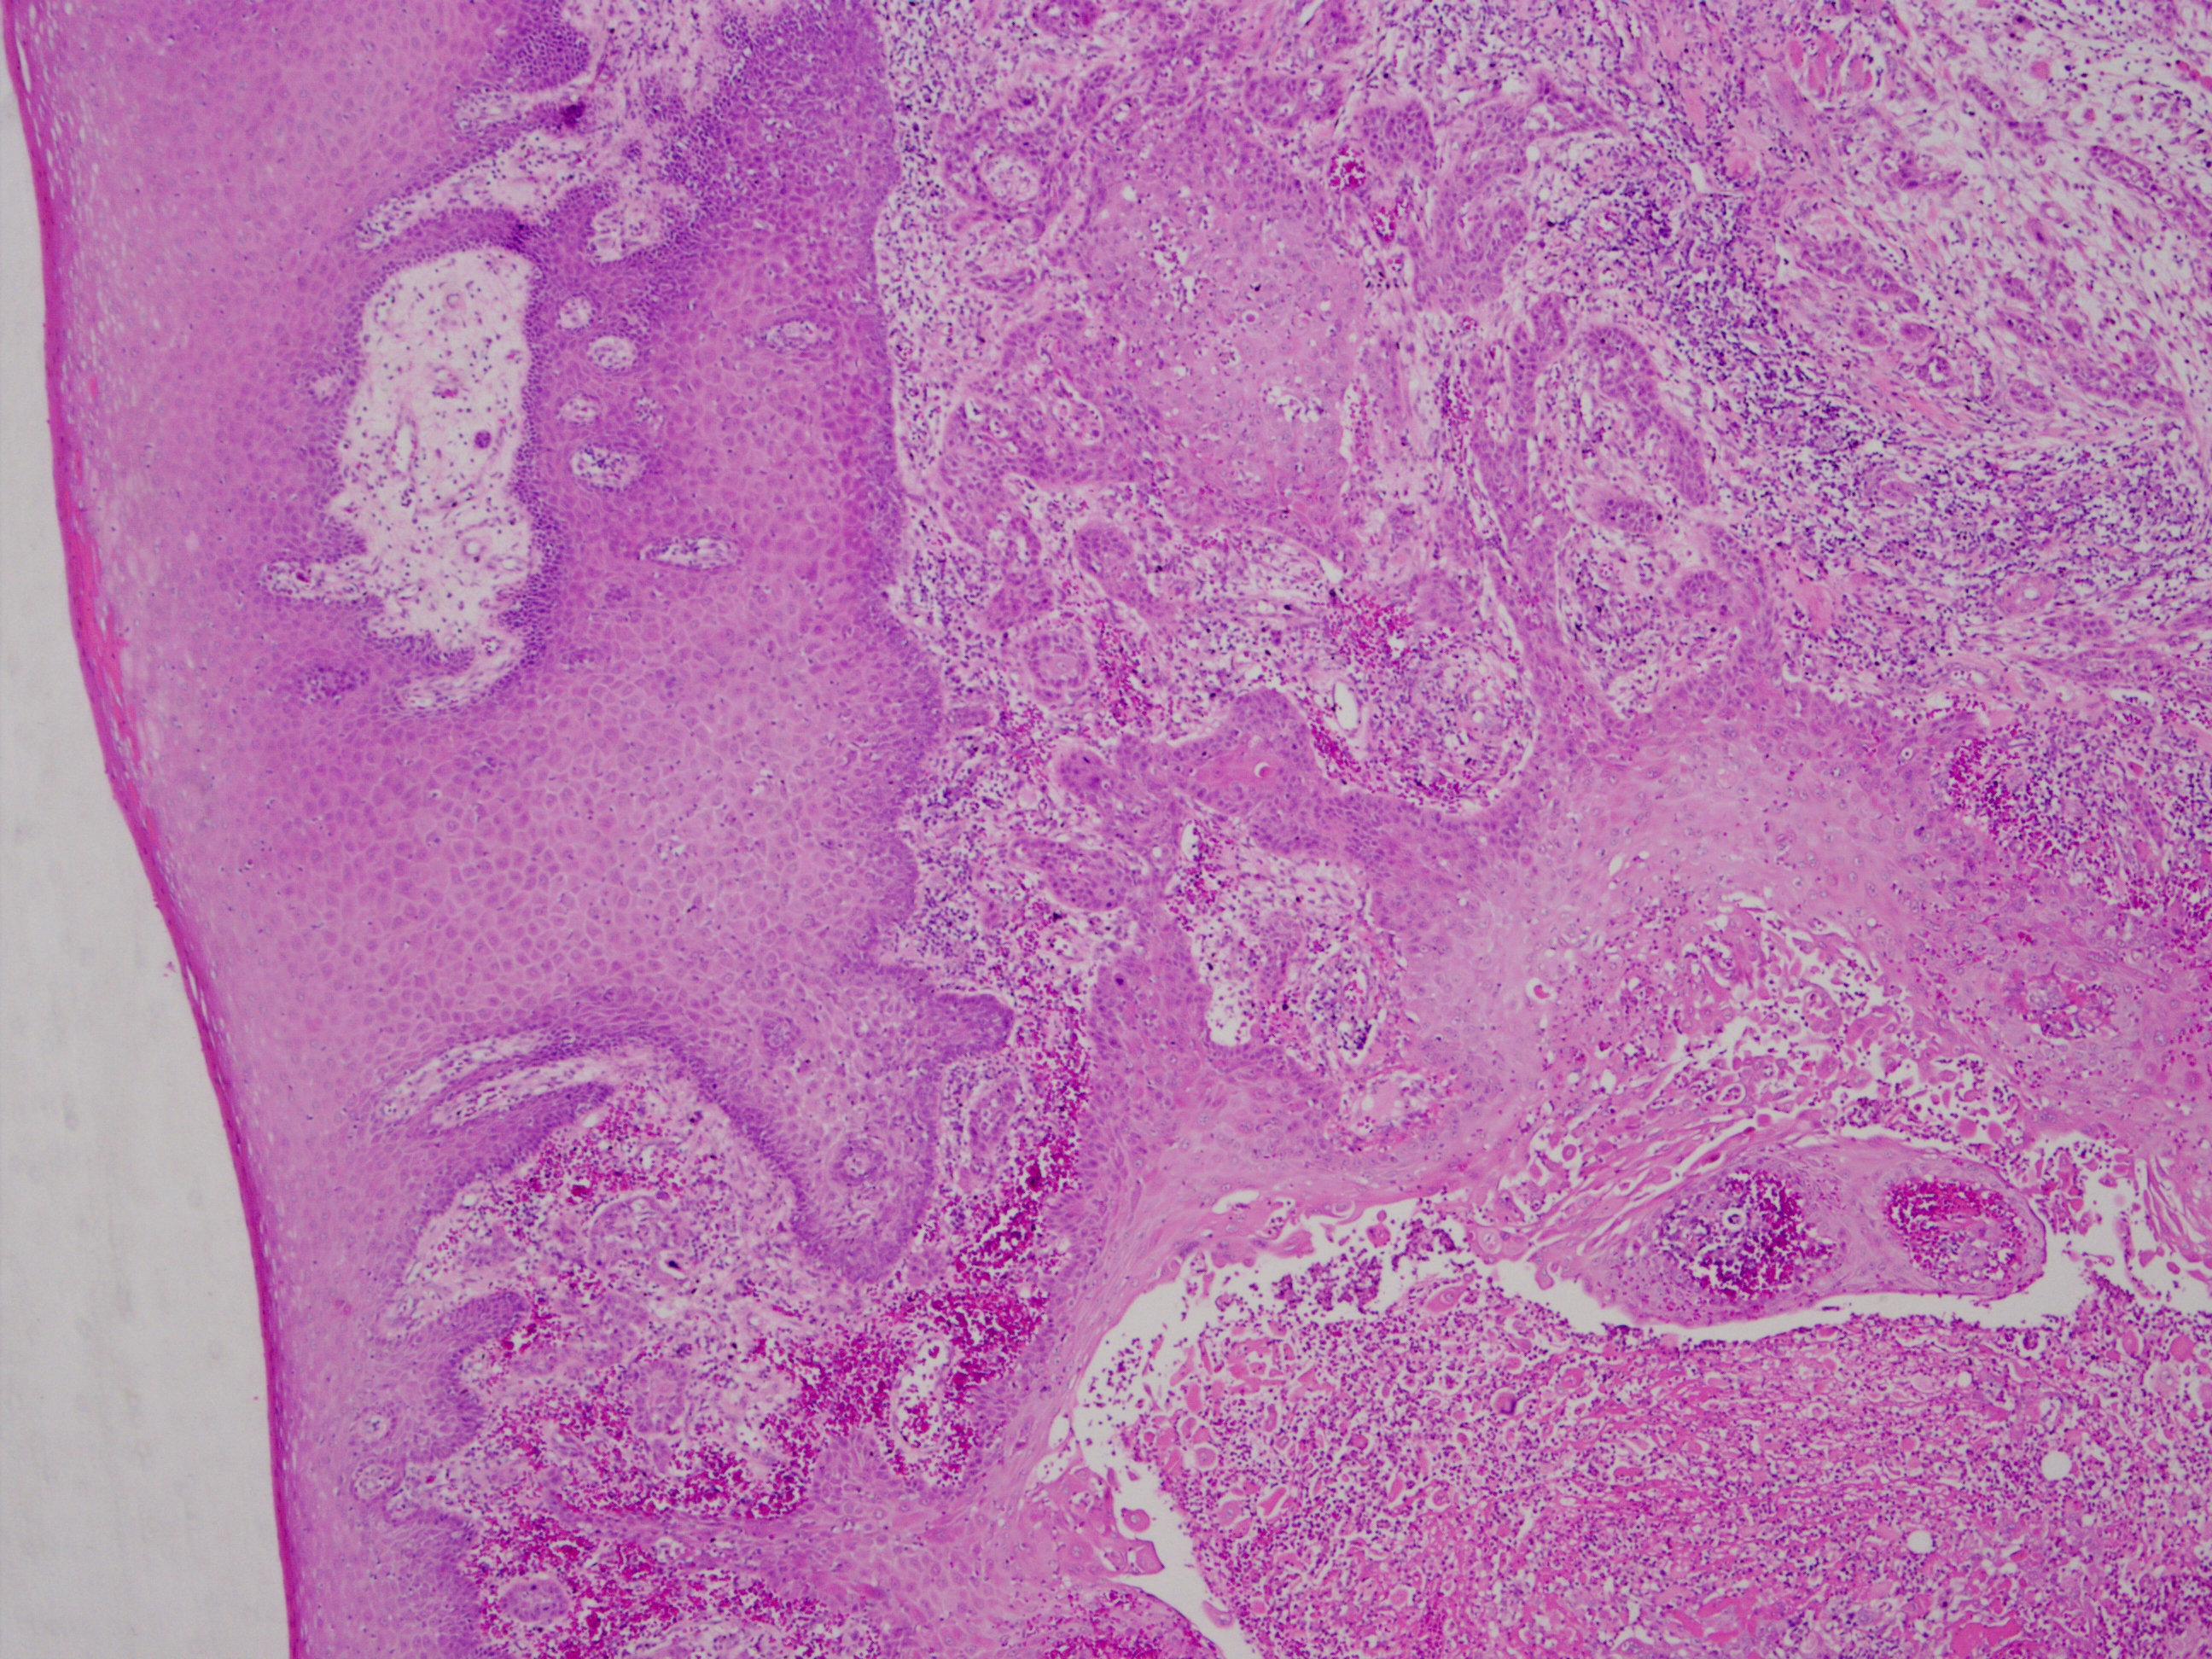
Image 1: H&E stain, original magnification x40.
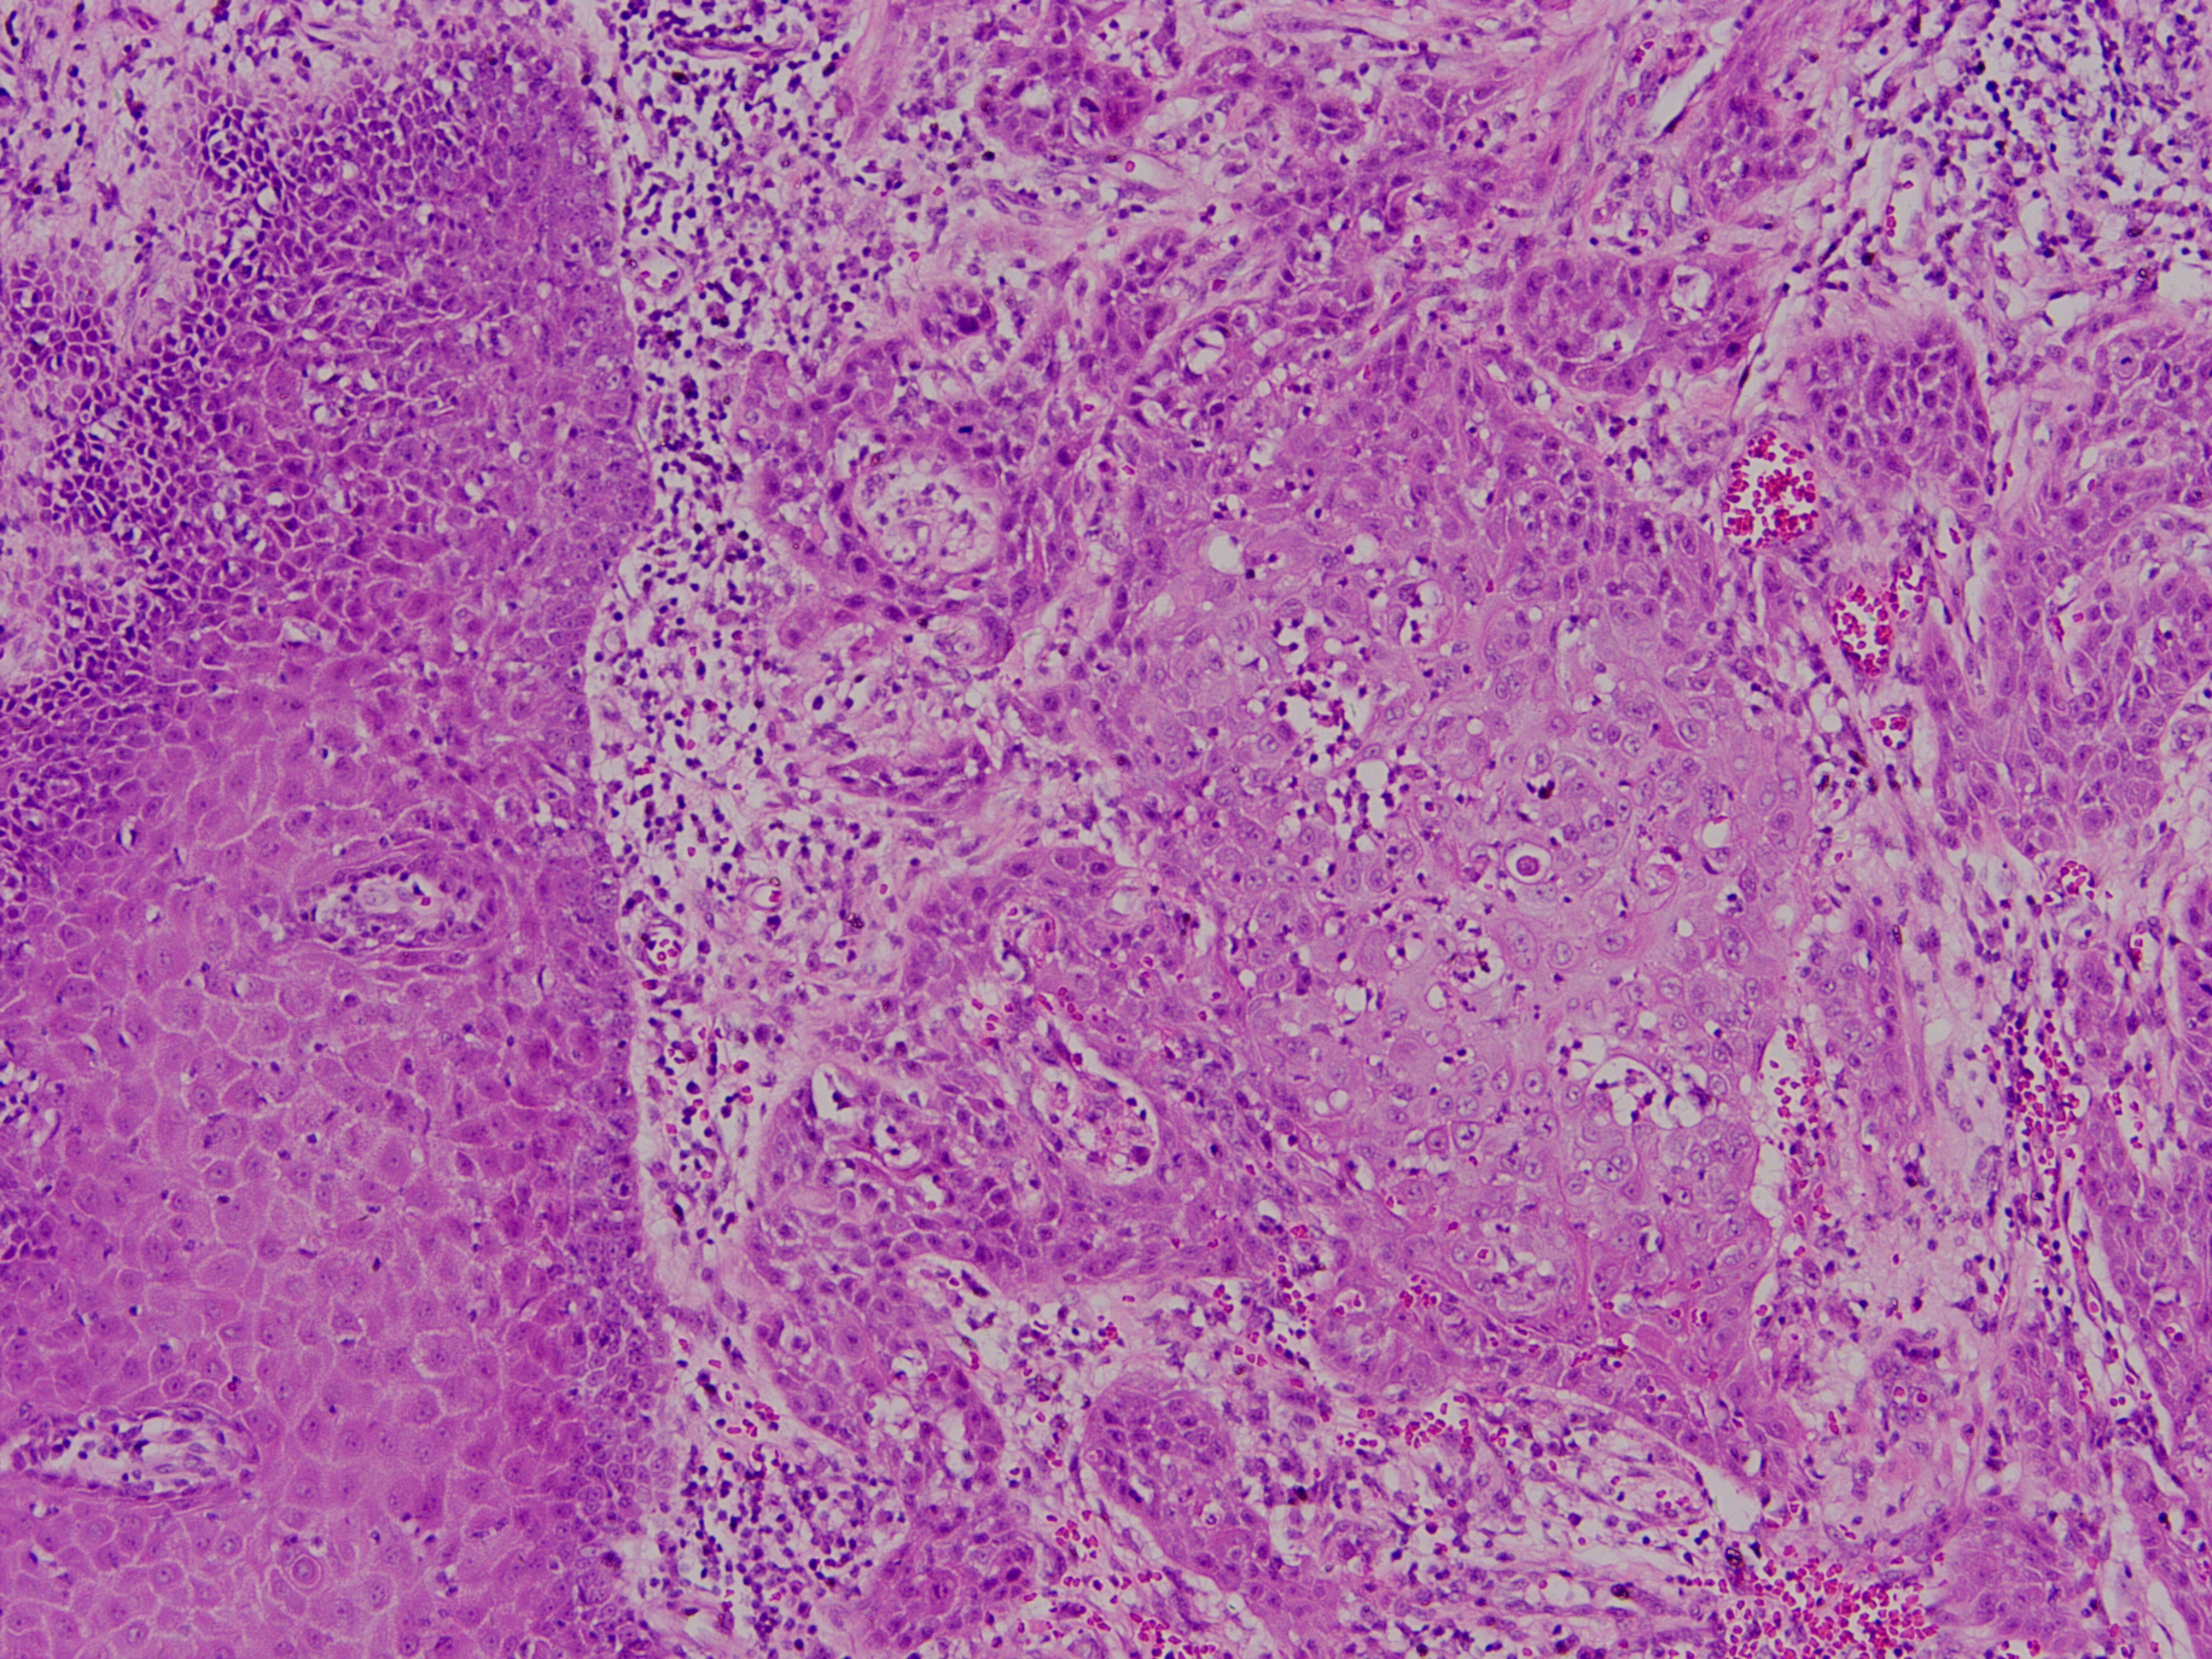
Image 2: H&E stain, original magnification x100.
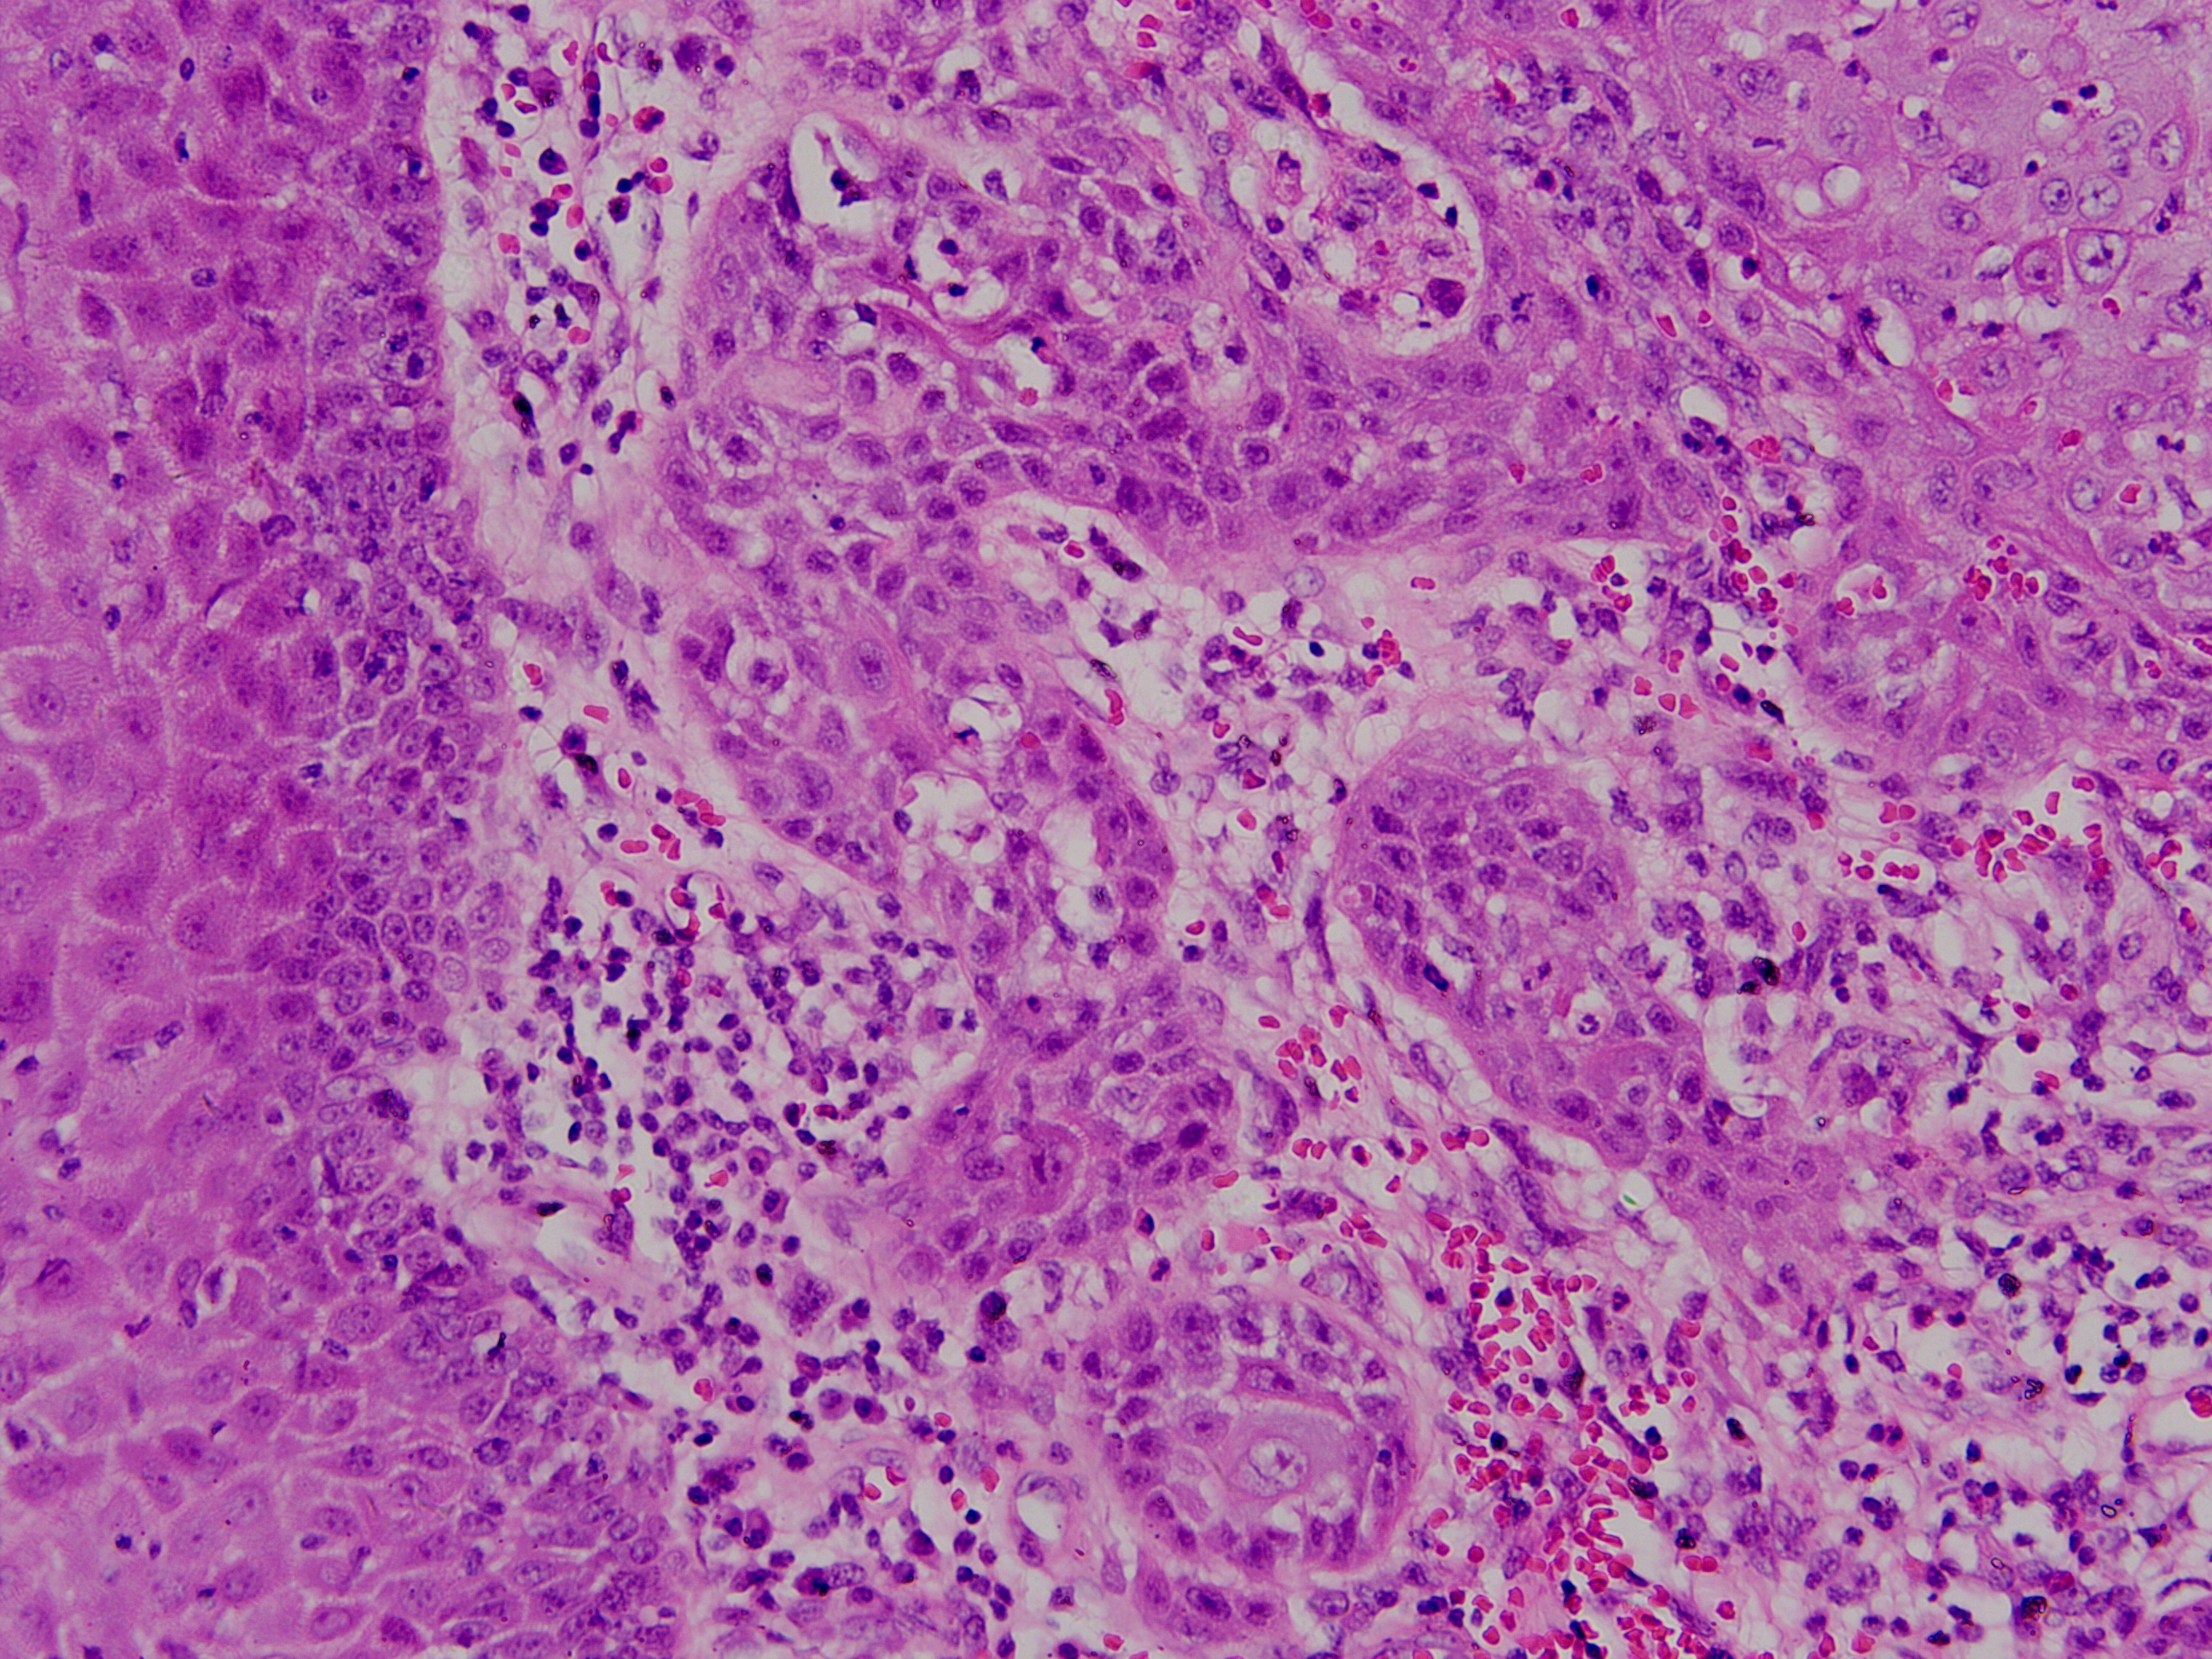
Image 3: H&E stain, original magnification x200.
Formalin-fixed, paraffin-embedded tissue from the tongue, stained with H&E; three microscope photos from the lesion.
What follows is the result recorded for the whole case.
The tumor was diagnosed as squamous cell carcinoma (SCC), moderately differentiated.